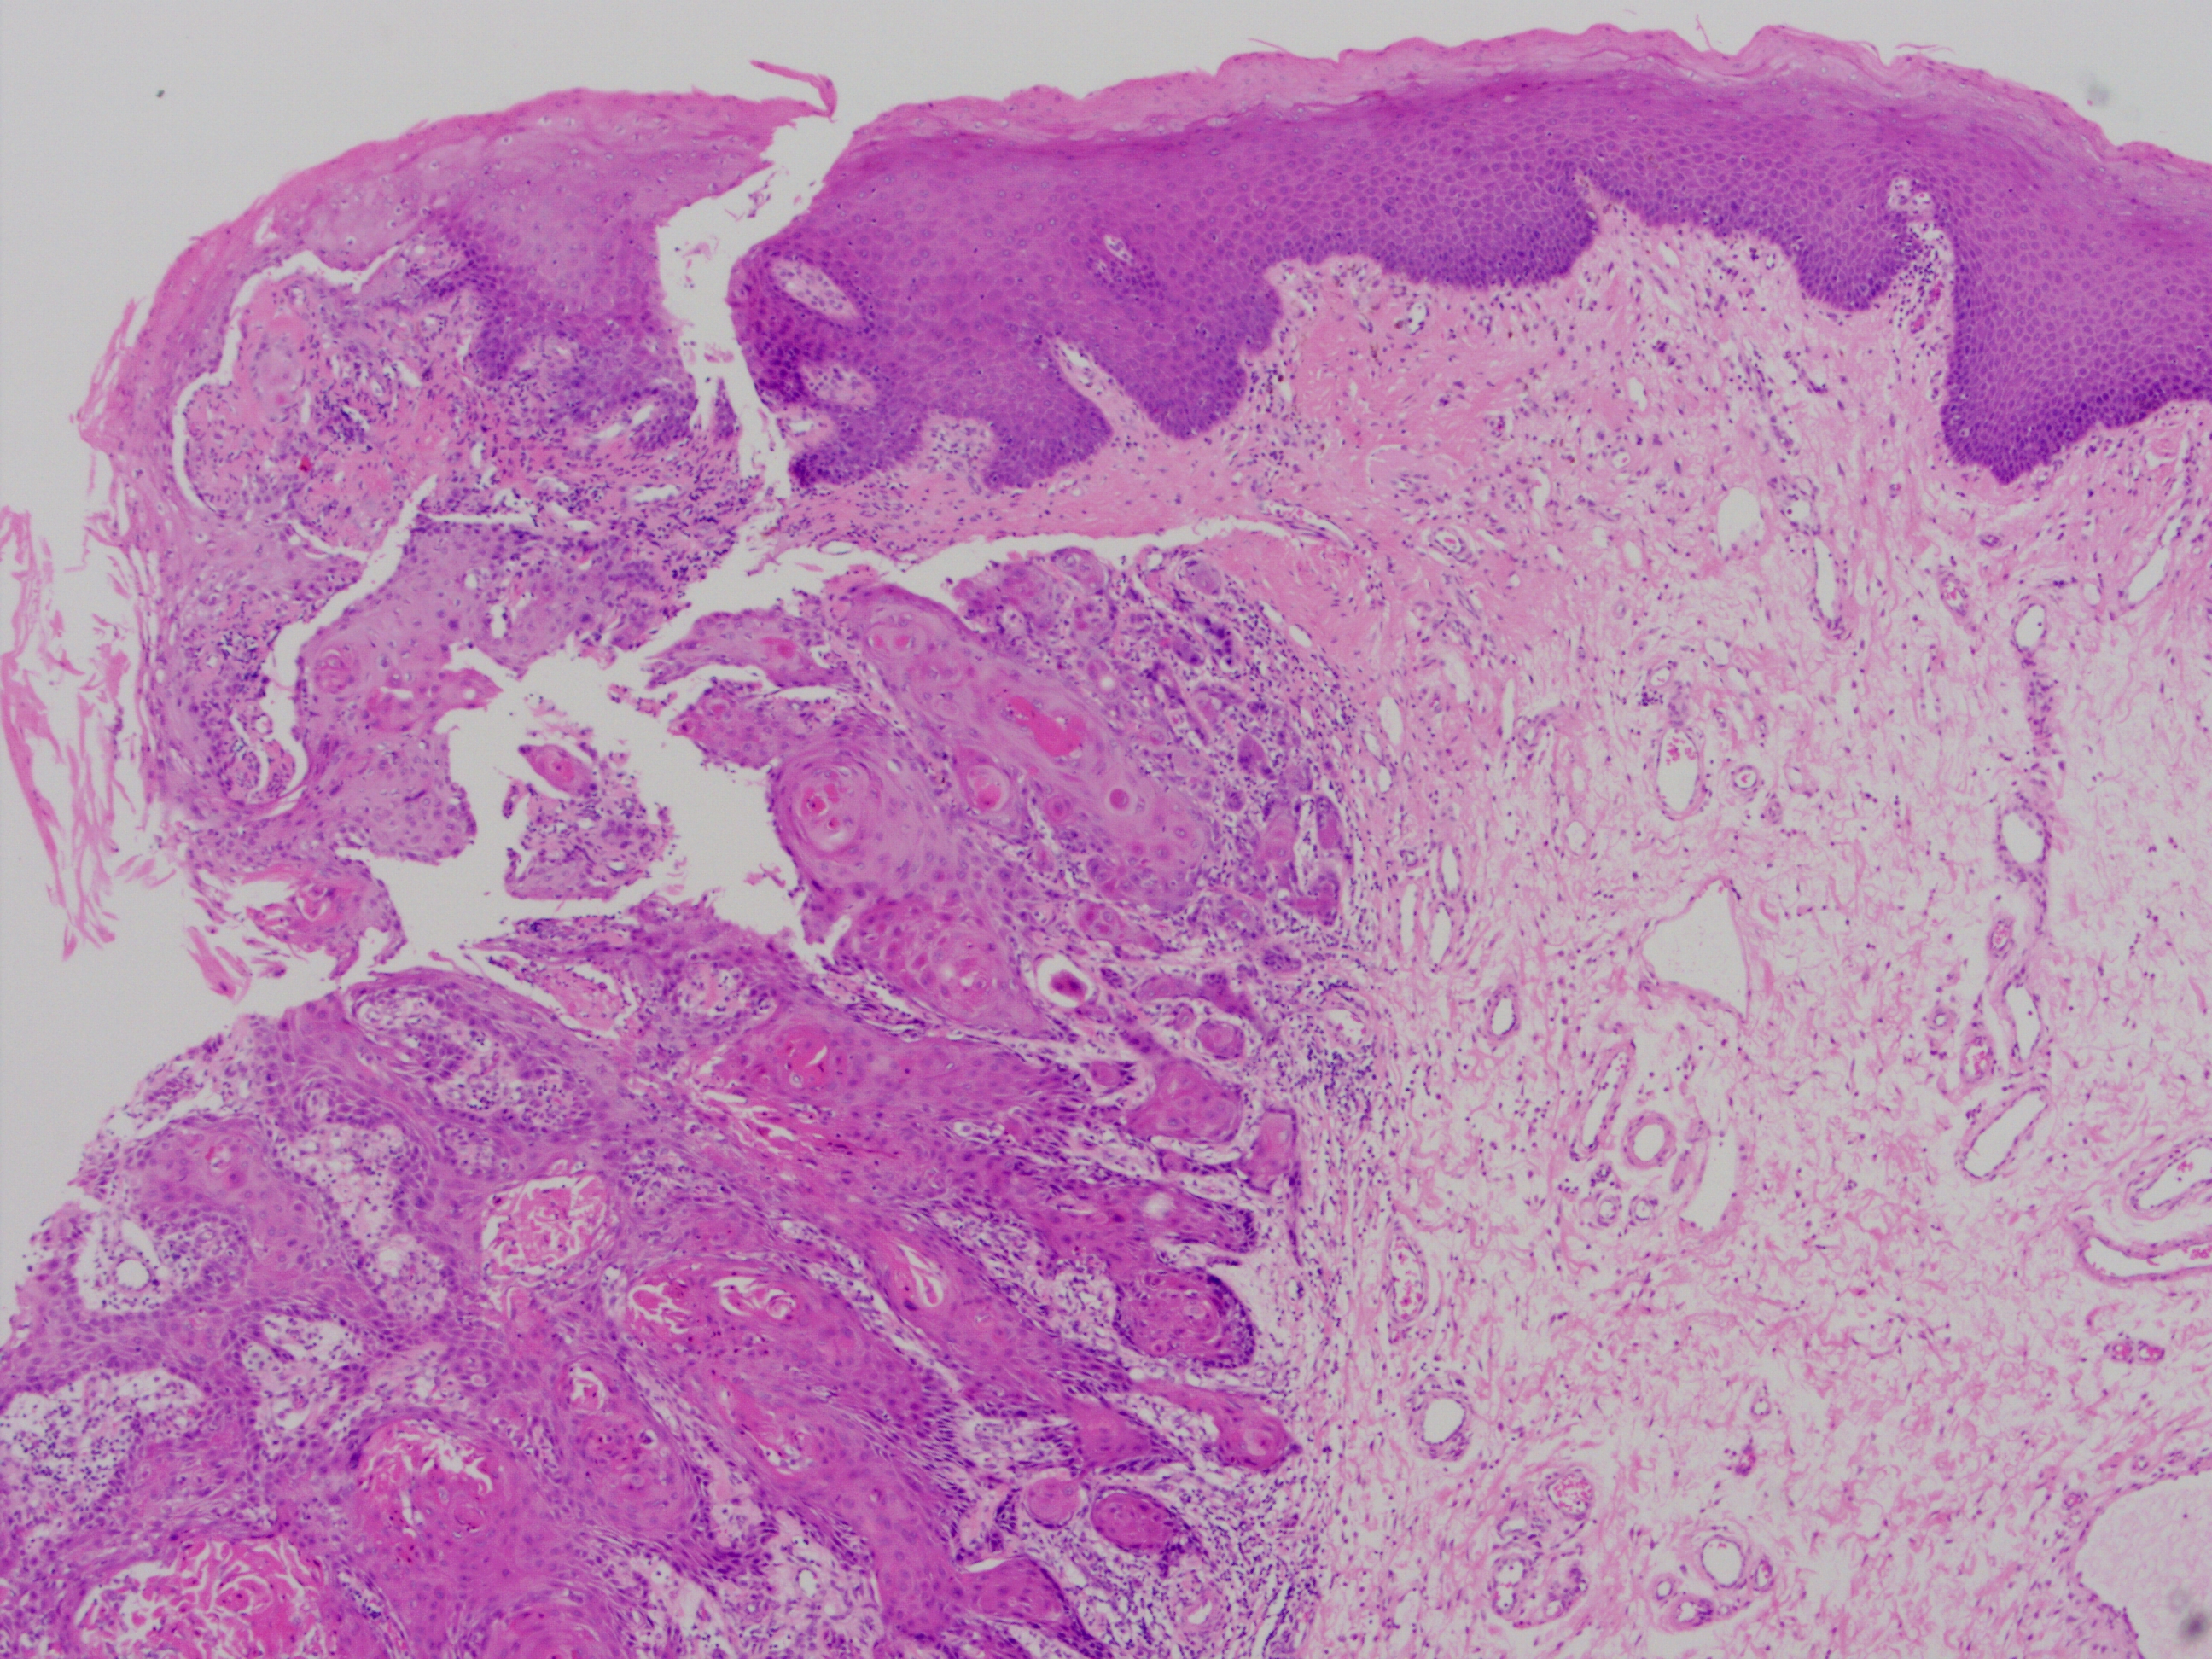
View 1: original magnification x40.
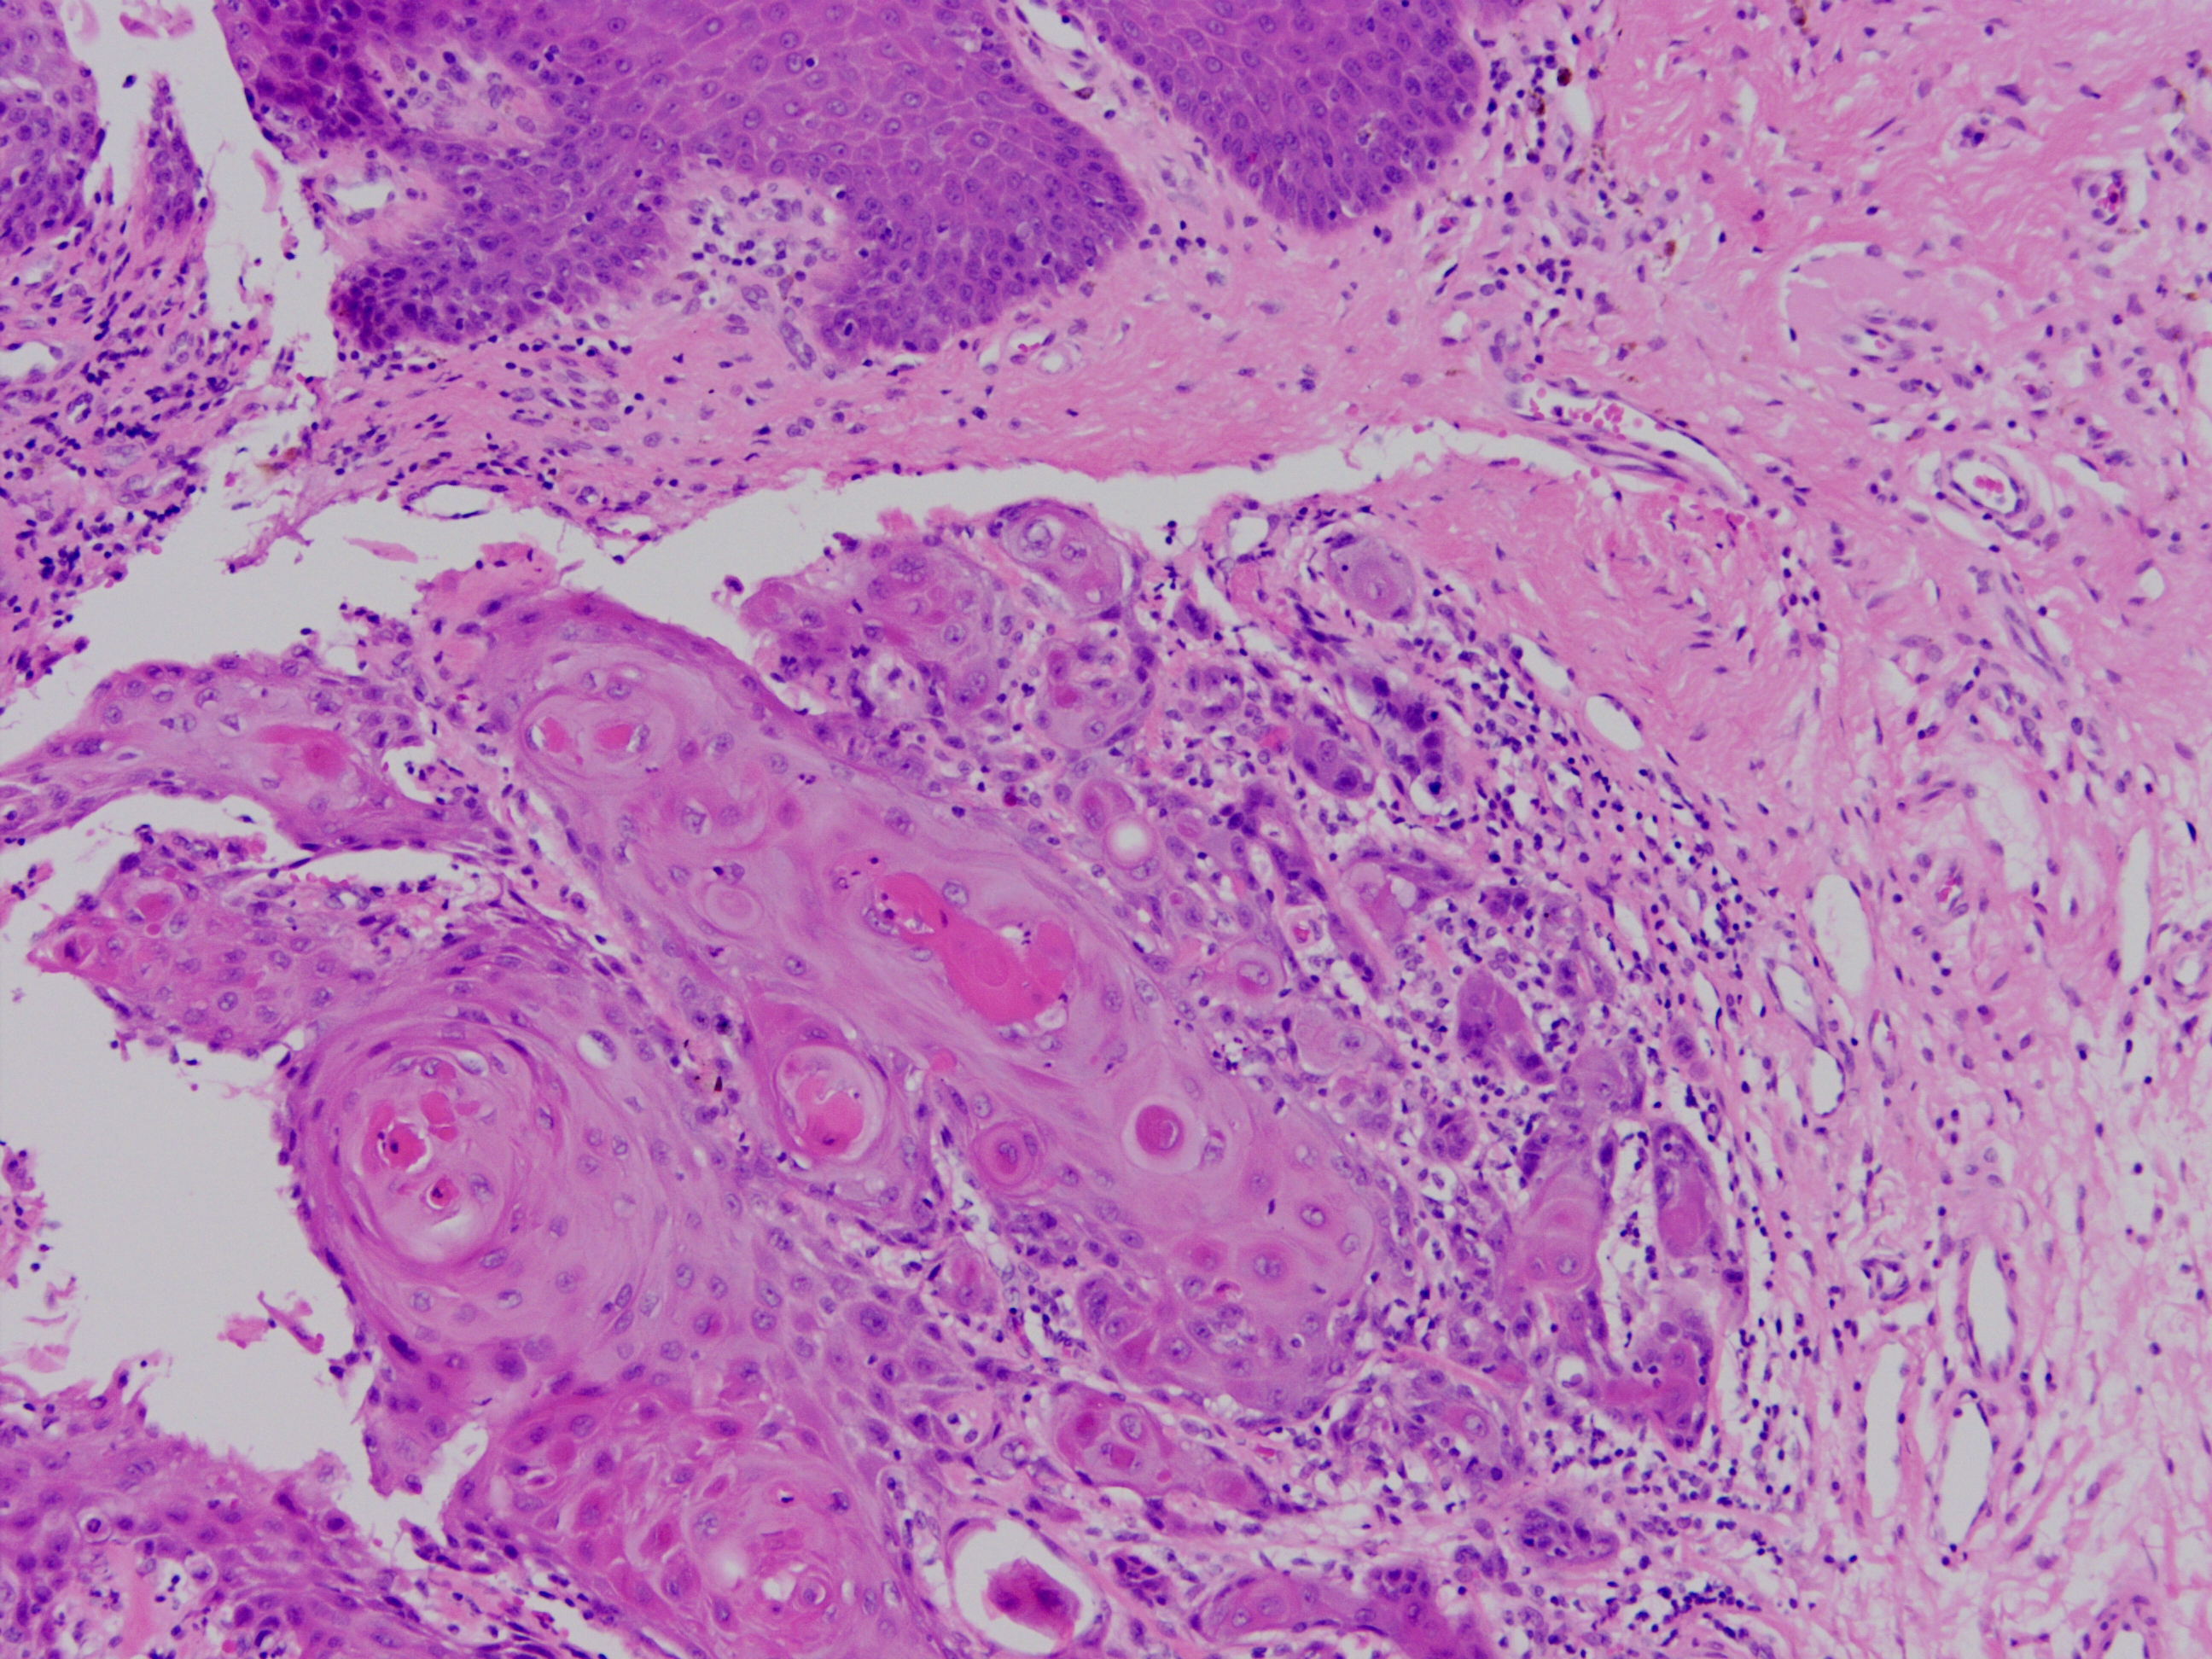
View 2: original magnification x100.
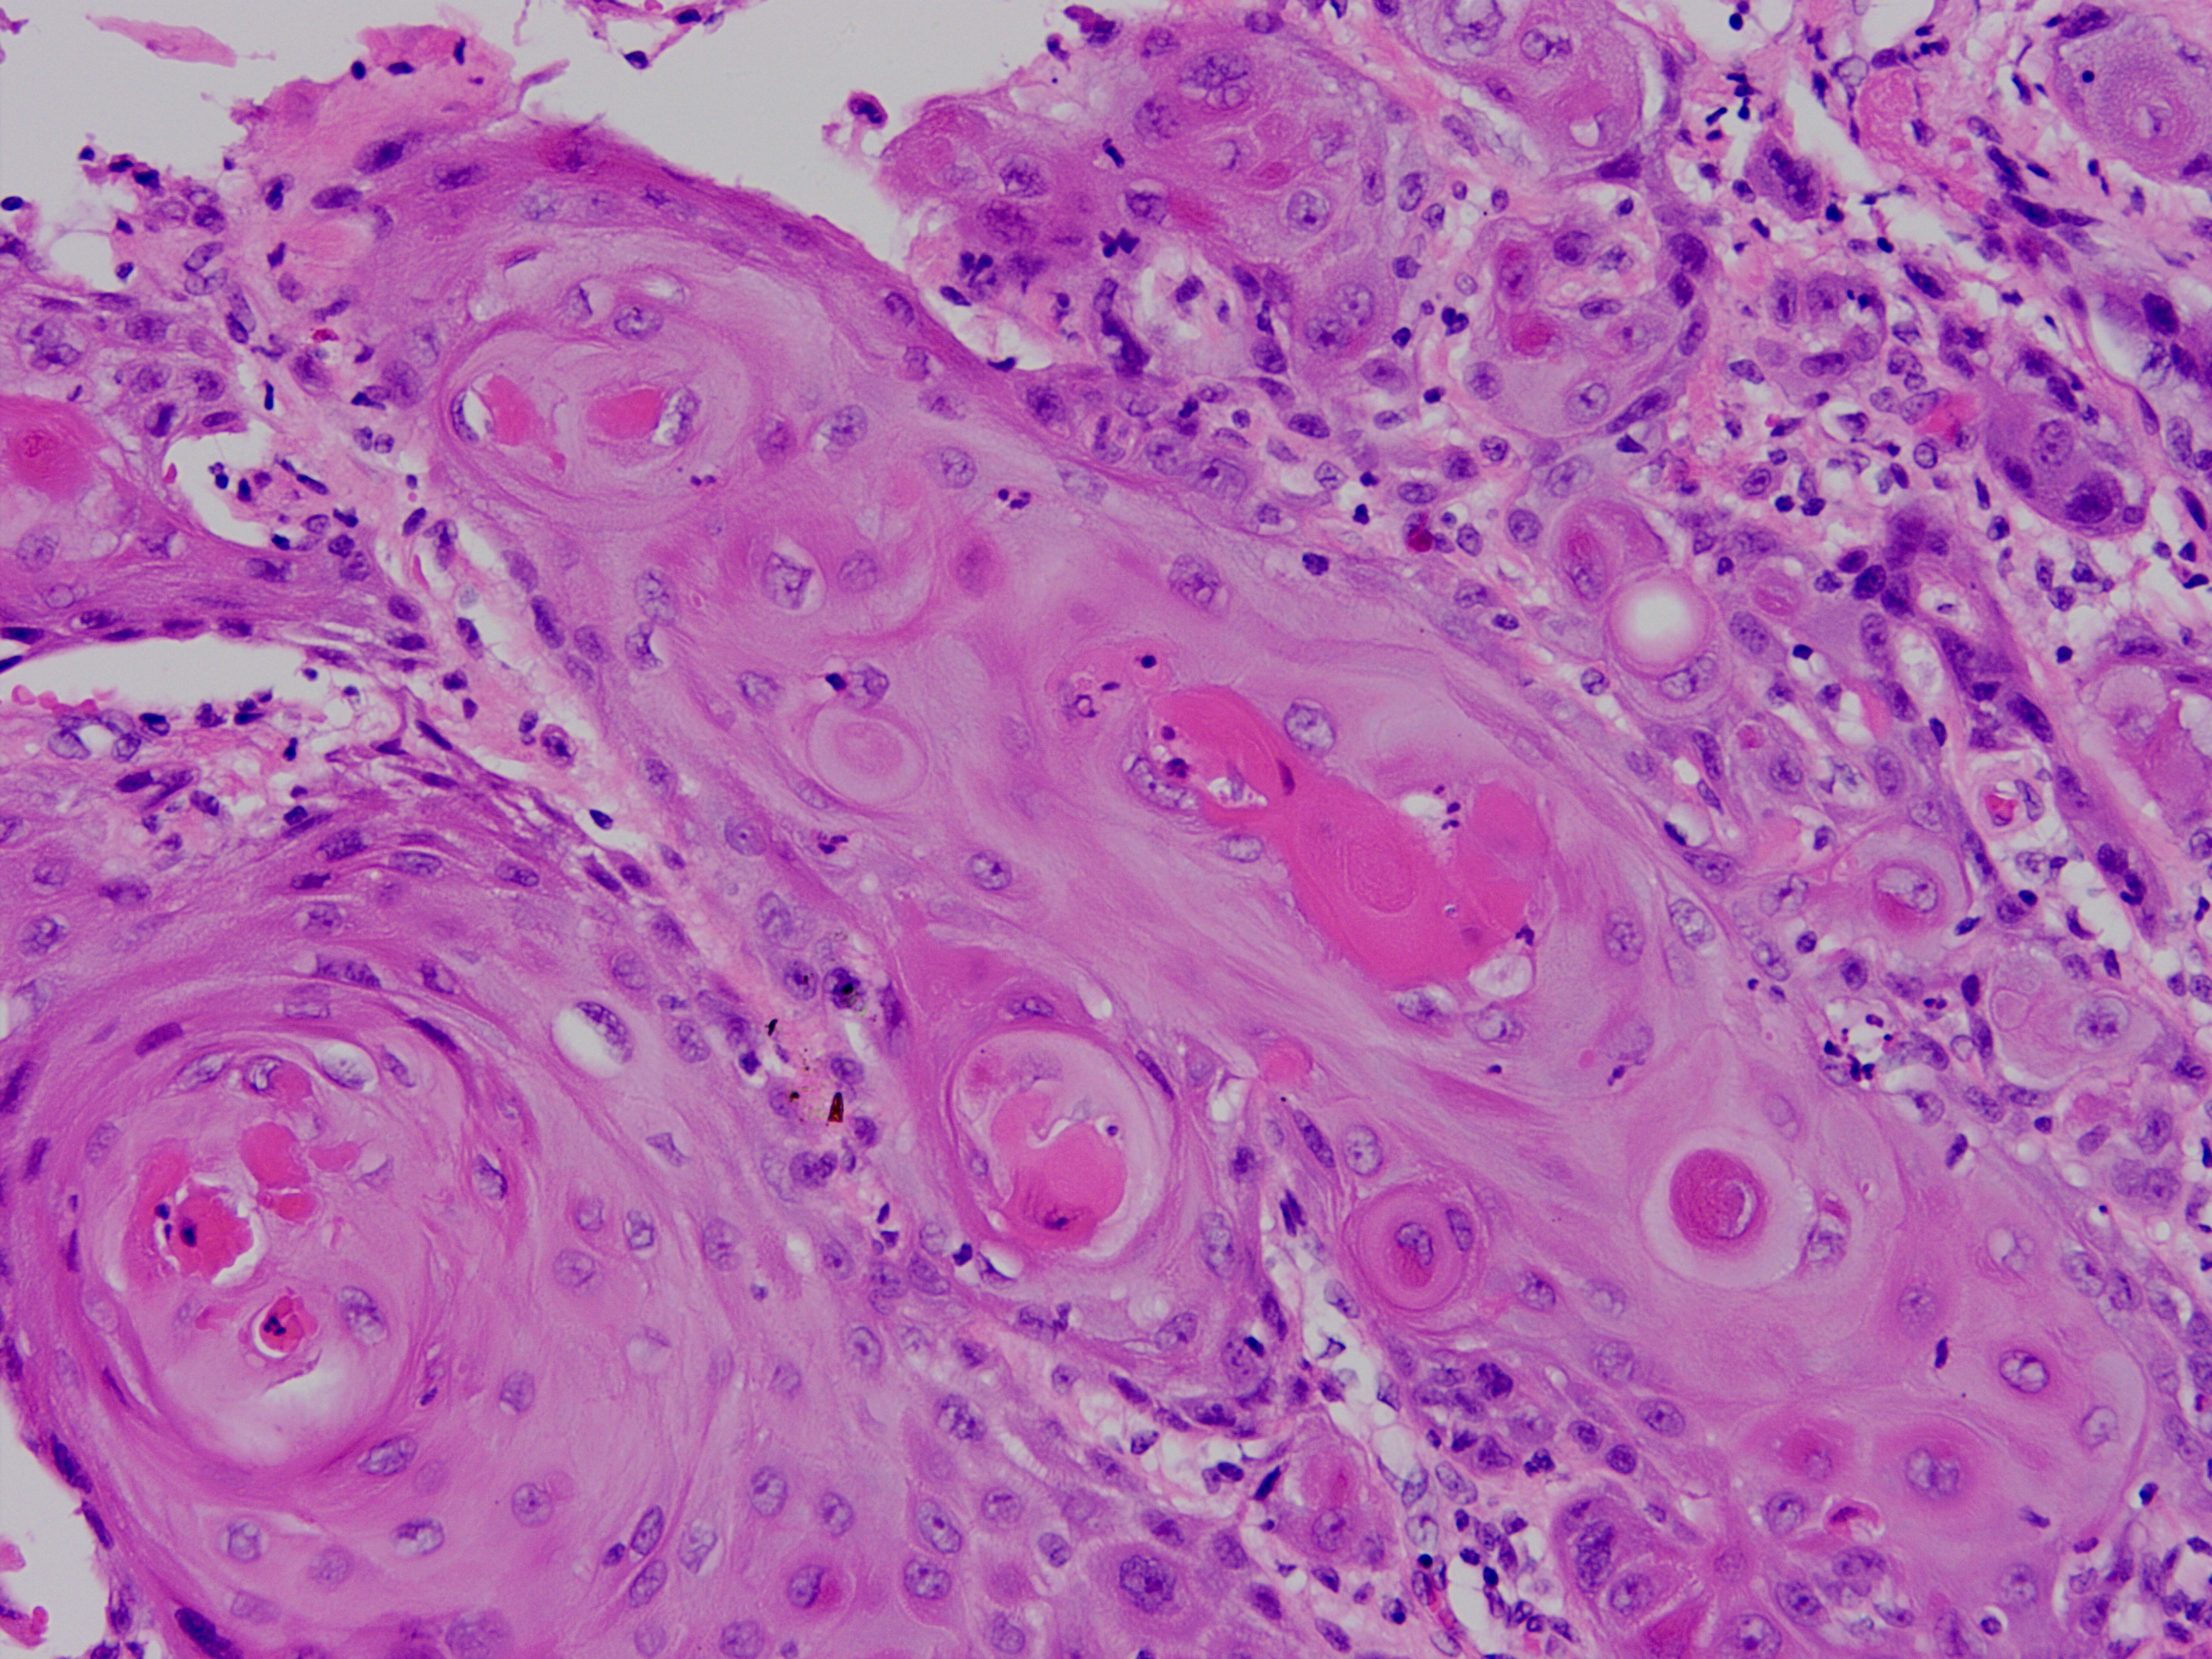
View 3: original magnification x200.
Paraffin section from the tongue, H&E: three views of one area from the tumor.
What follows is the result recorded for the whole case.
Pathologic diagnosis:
Squamous cell carcinoma, moderately differentiated.